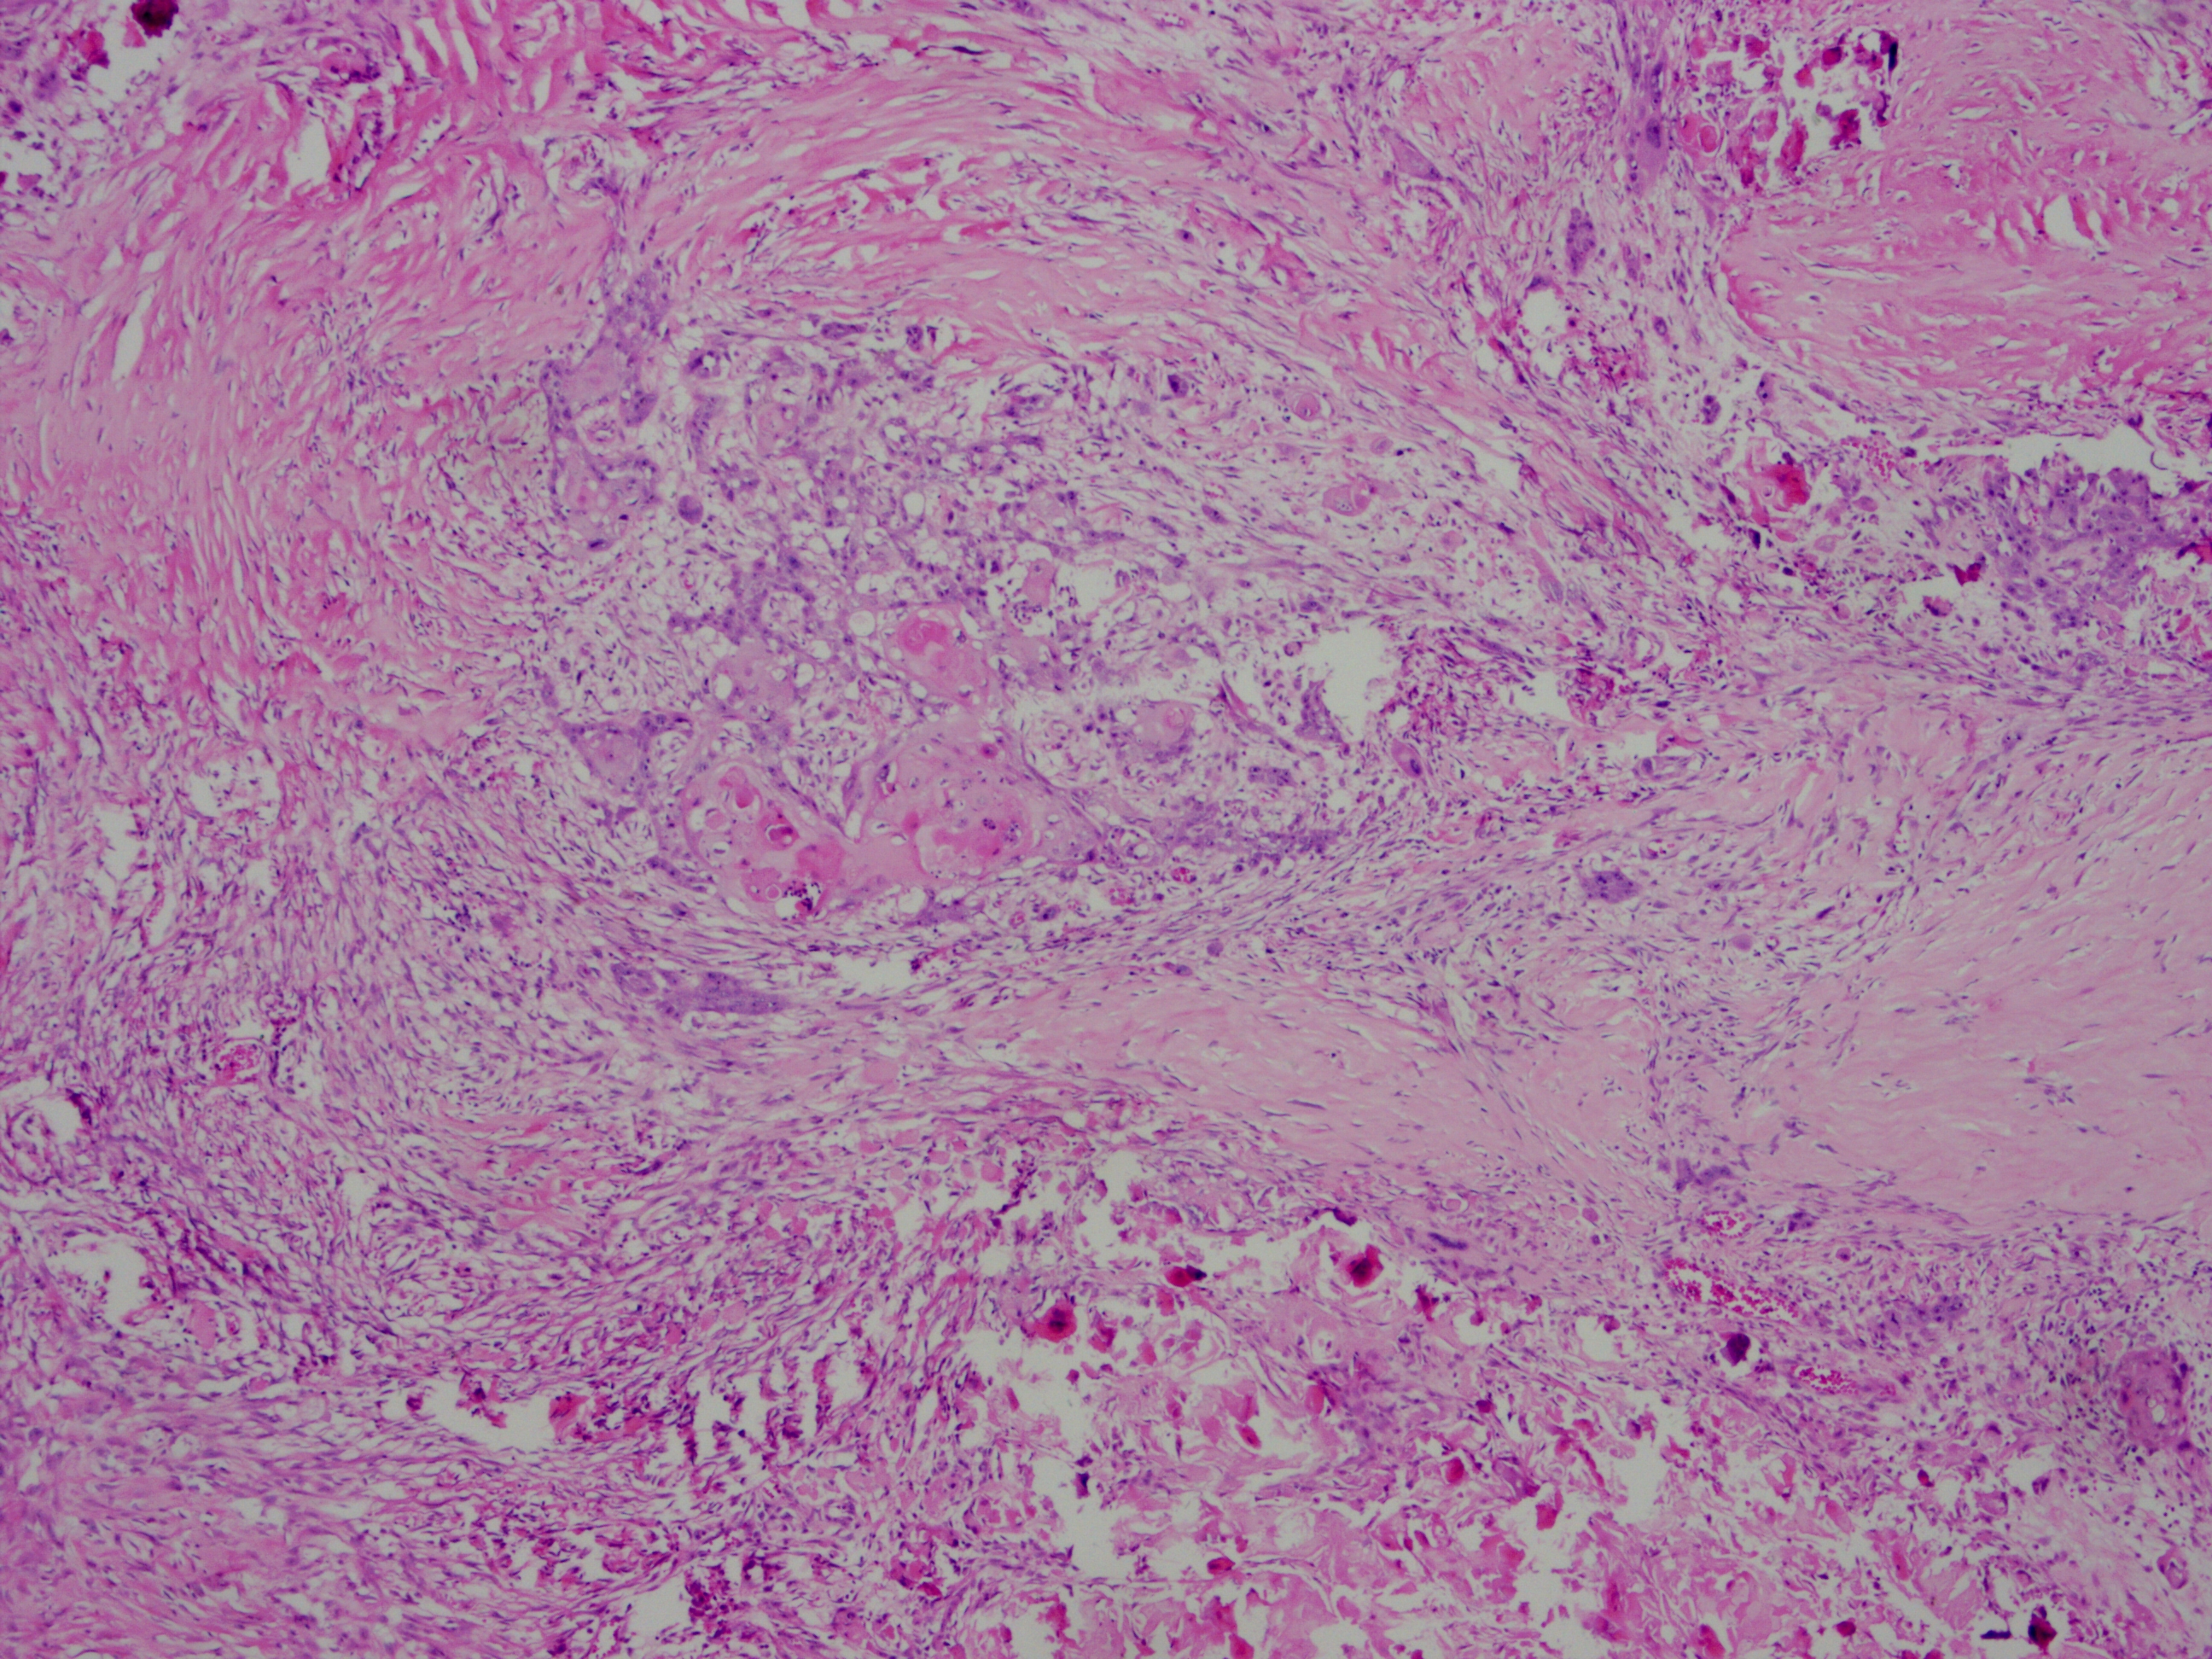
View 1: 4× objective.
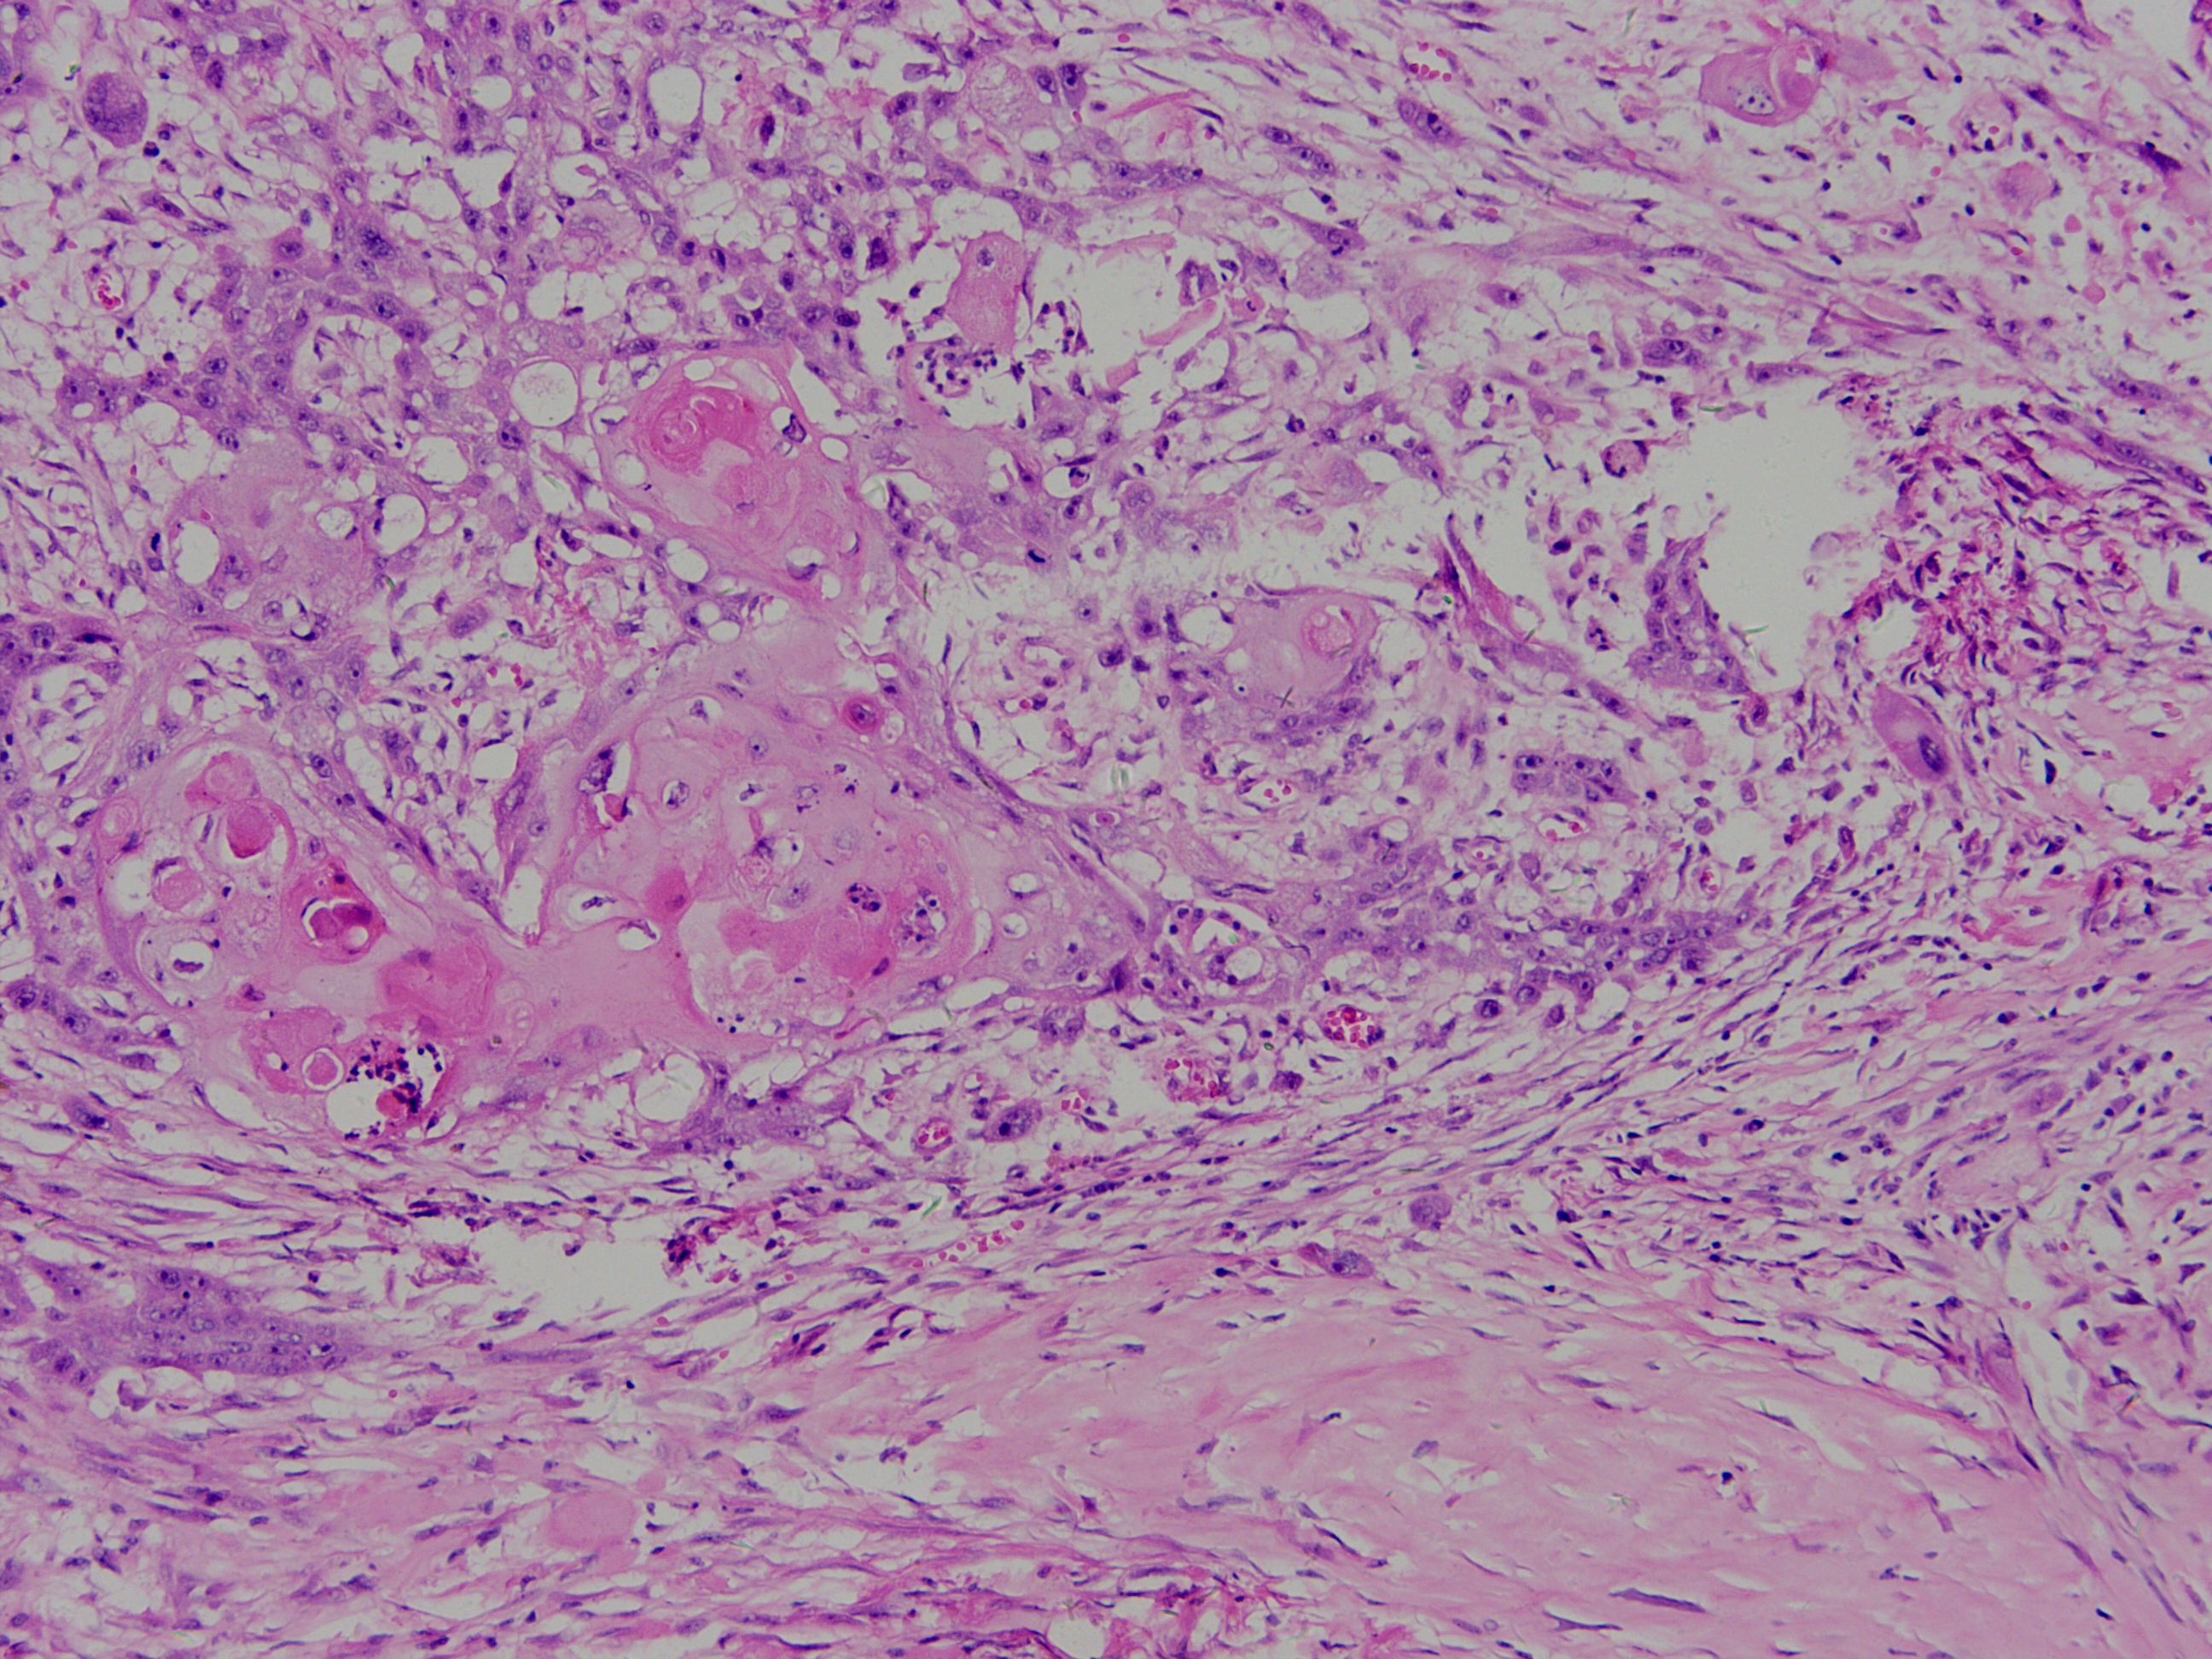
View 2: 10× objective.
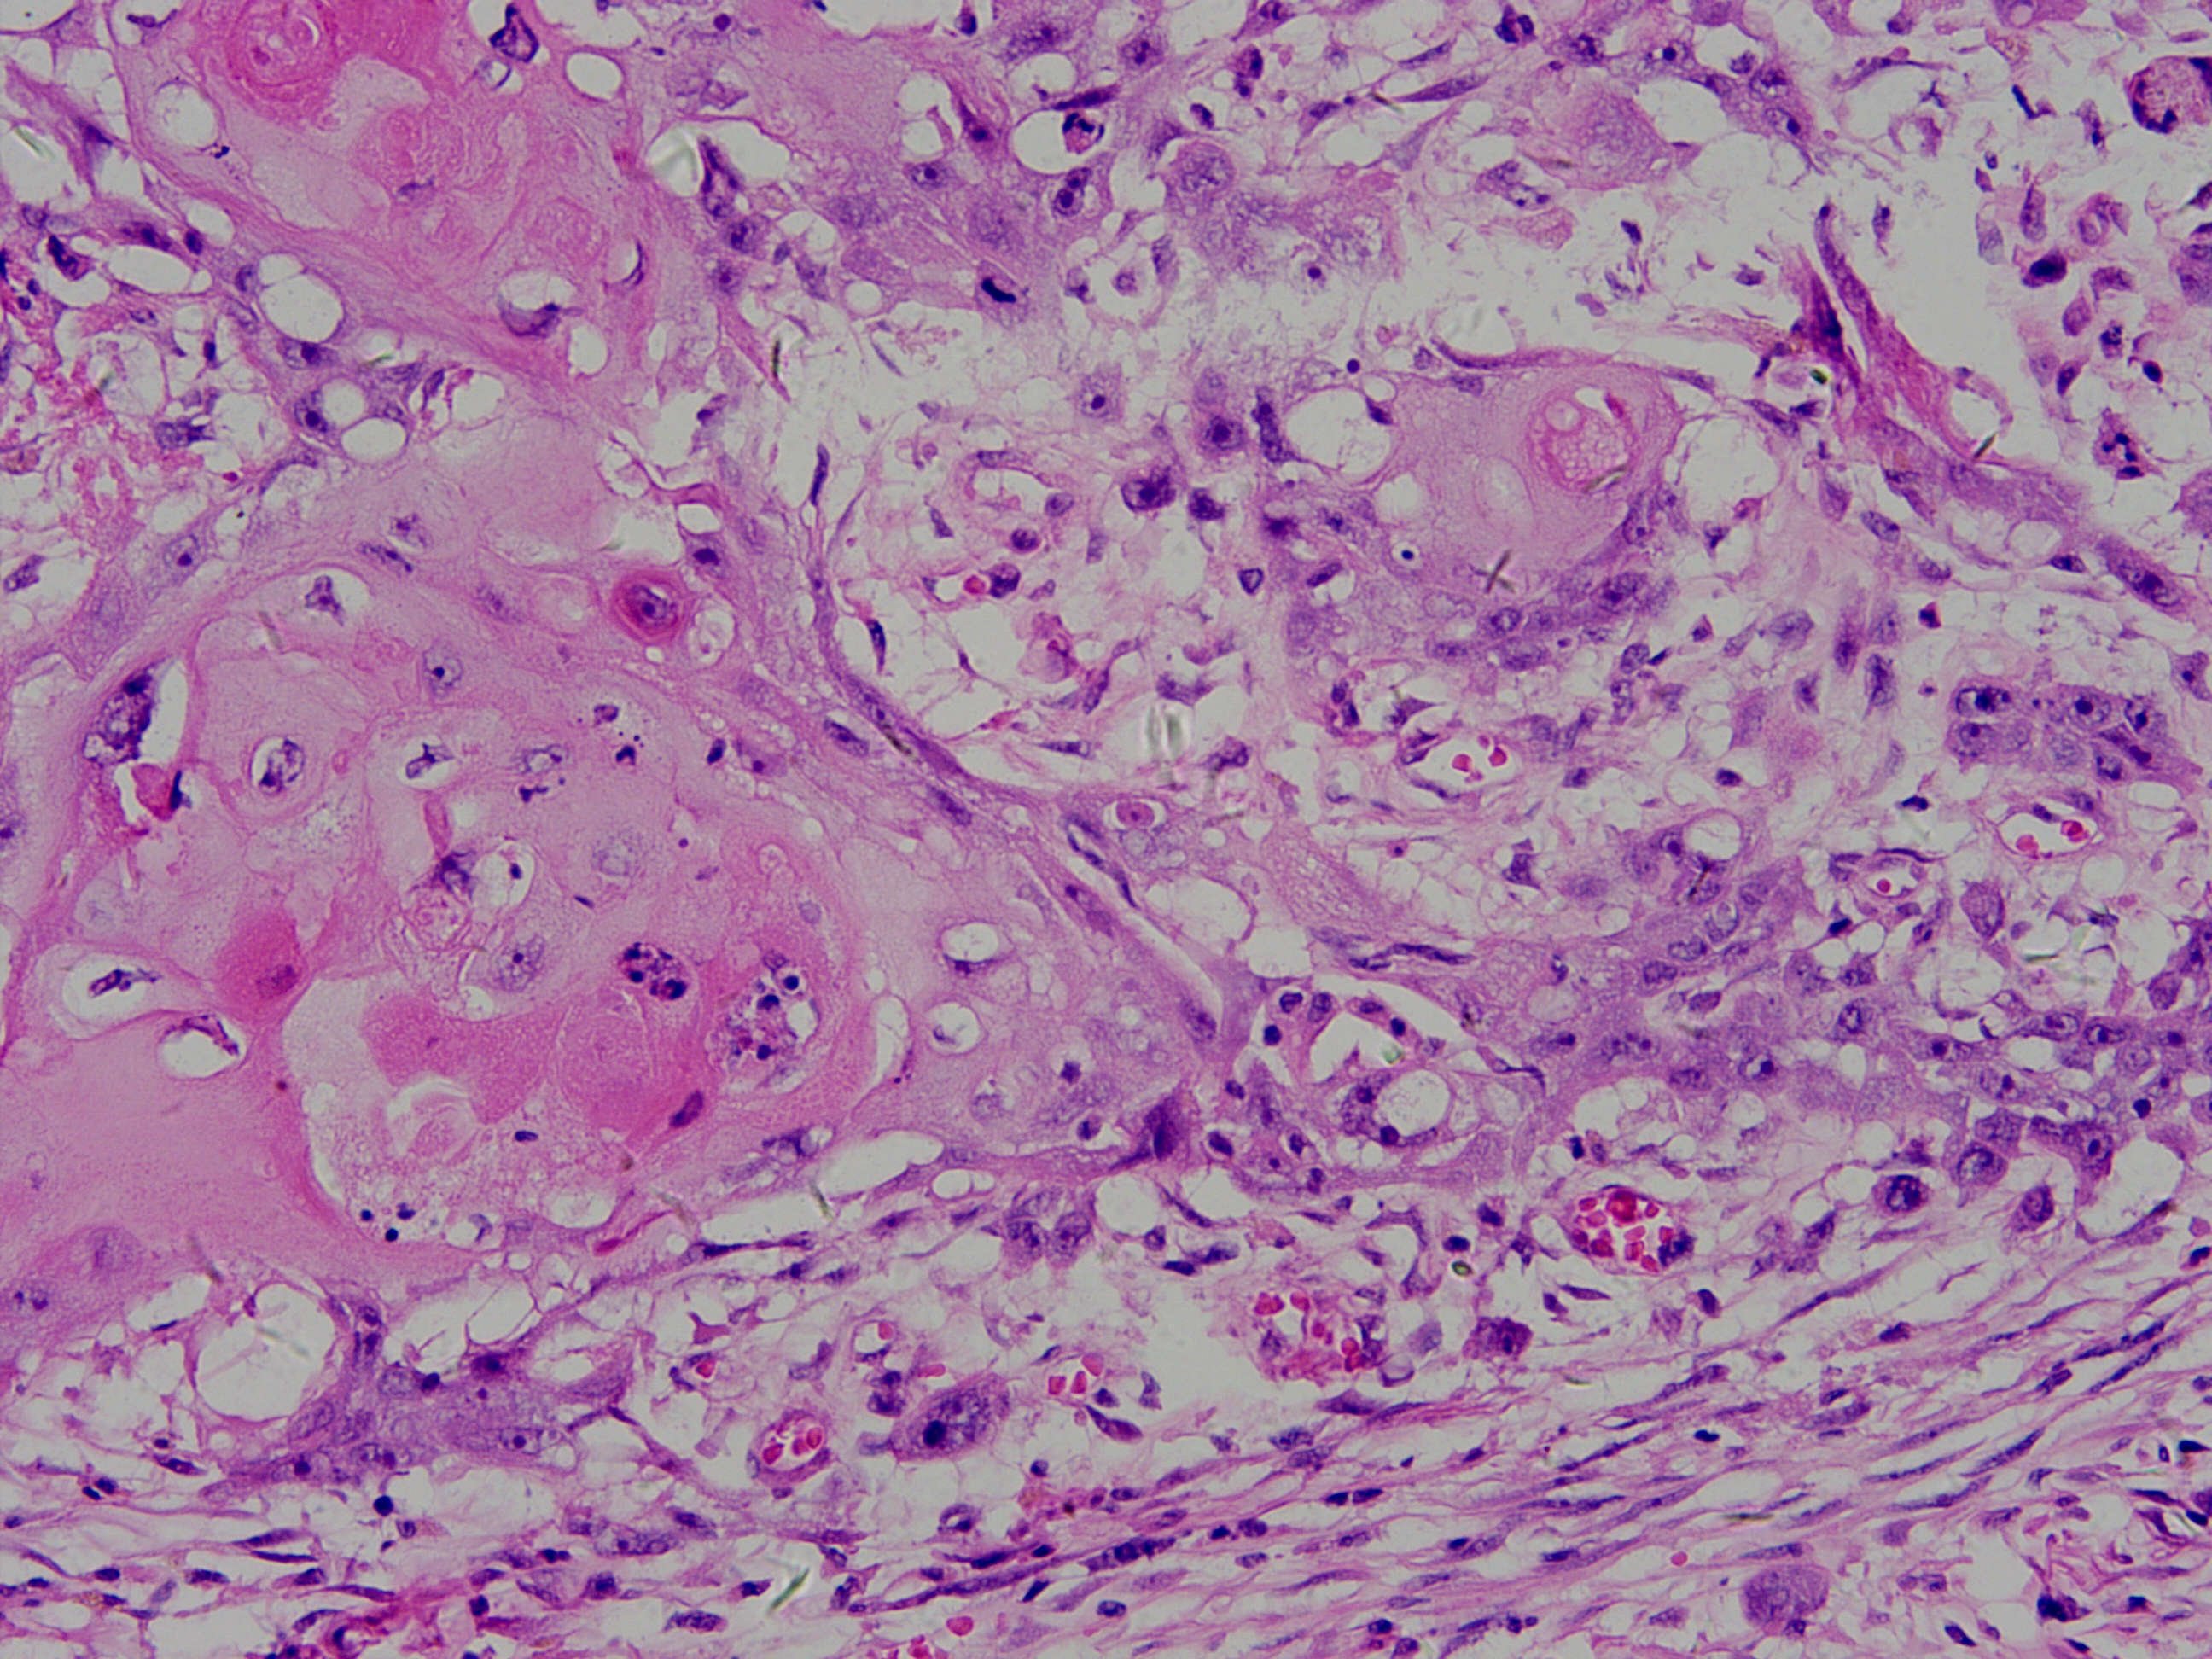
View 3: 20× objective.
Light microscopy, hematoxylin and eosin stain, tissue from the tongue. In view is the tumor.
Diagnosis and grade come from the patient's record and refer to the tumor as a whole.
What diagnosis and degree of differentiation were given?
Squamous cell carcinoma, moderately differentiated.